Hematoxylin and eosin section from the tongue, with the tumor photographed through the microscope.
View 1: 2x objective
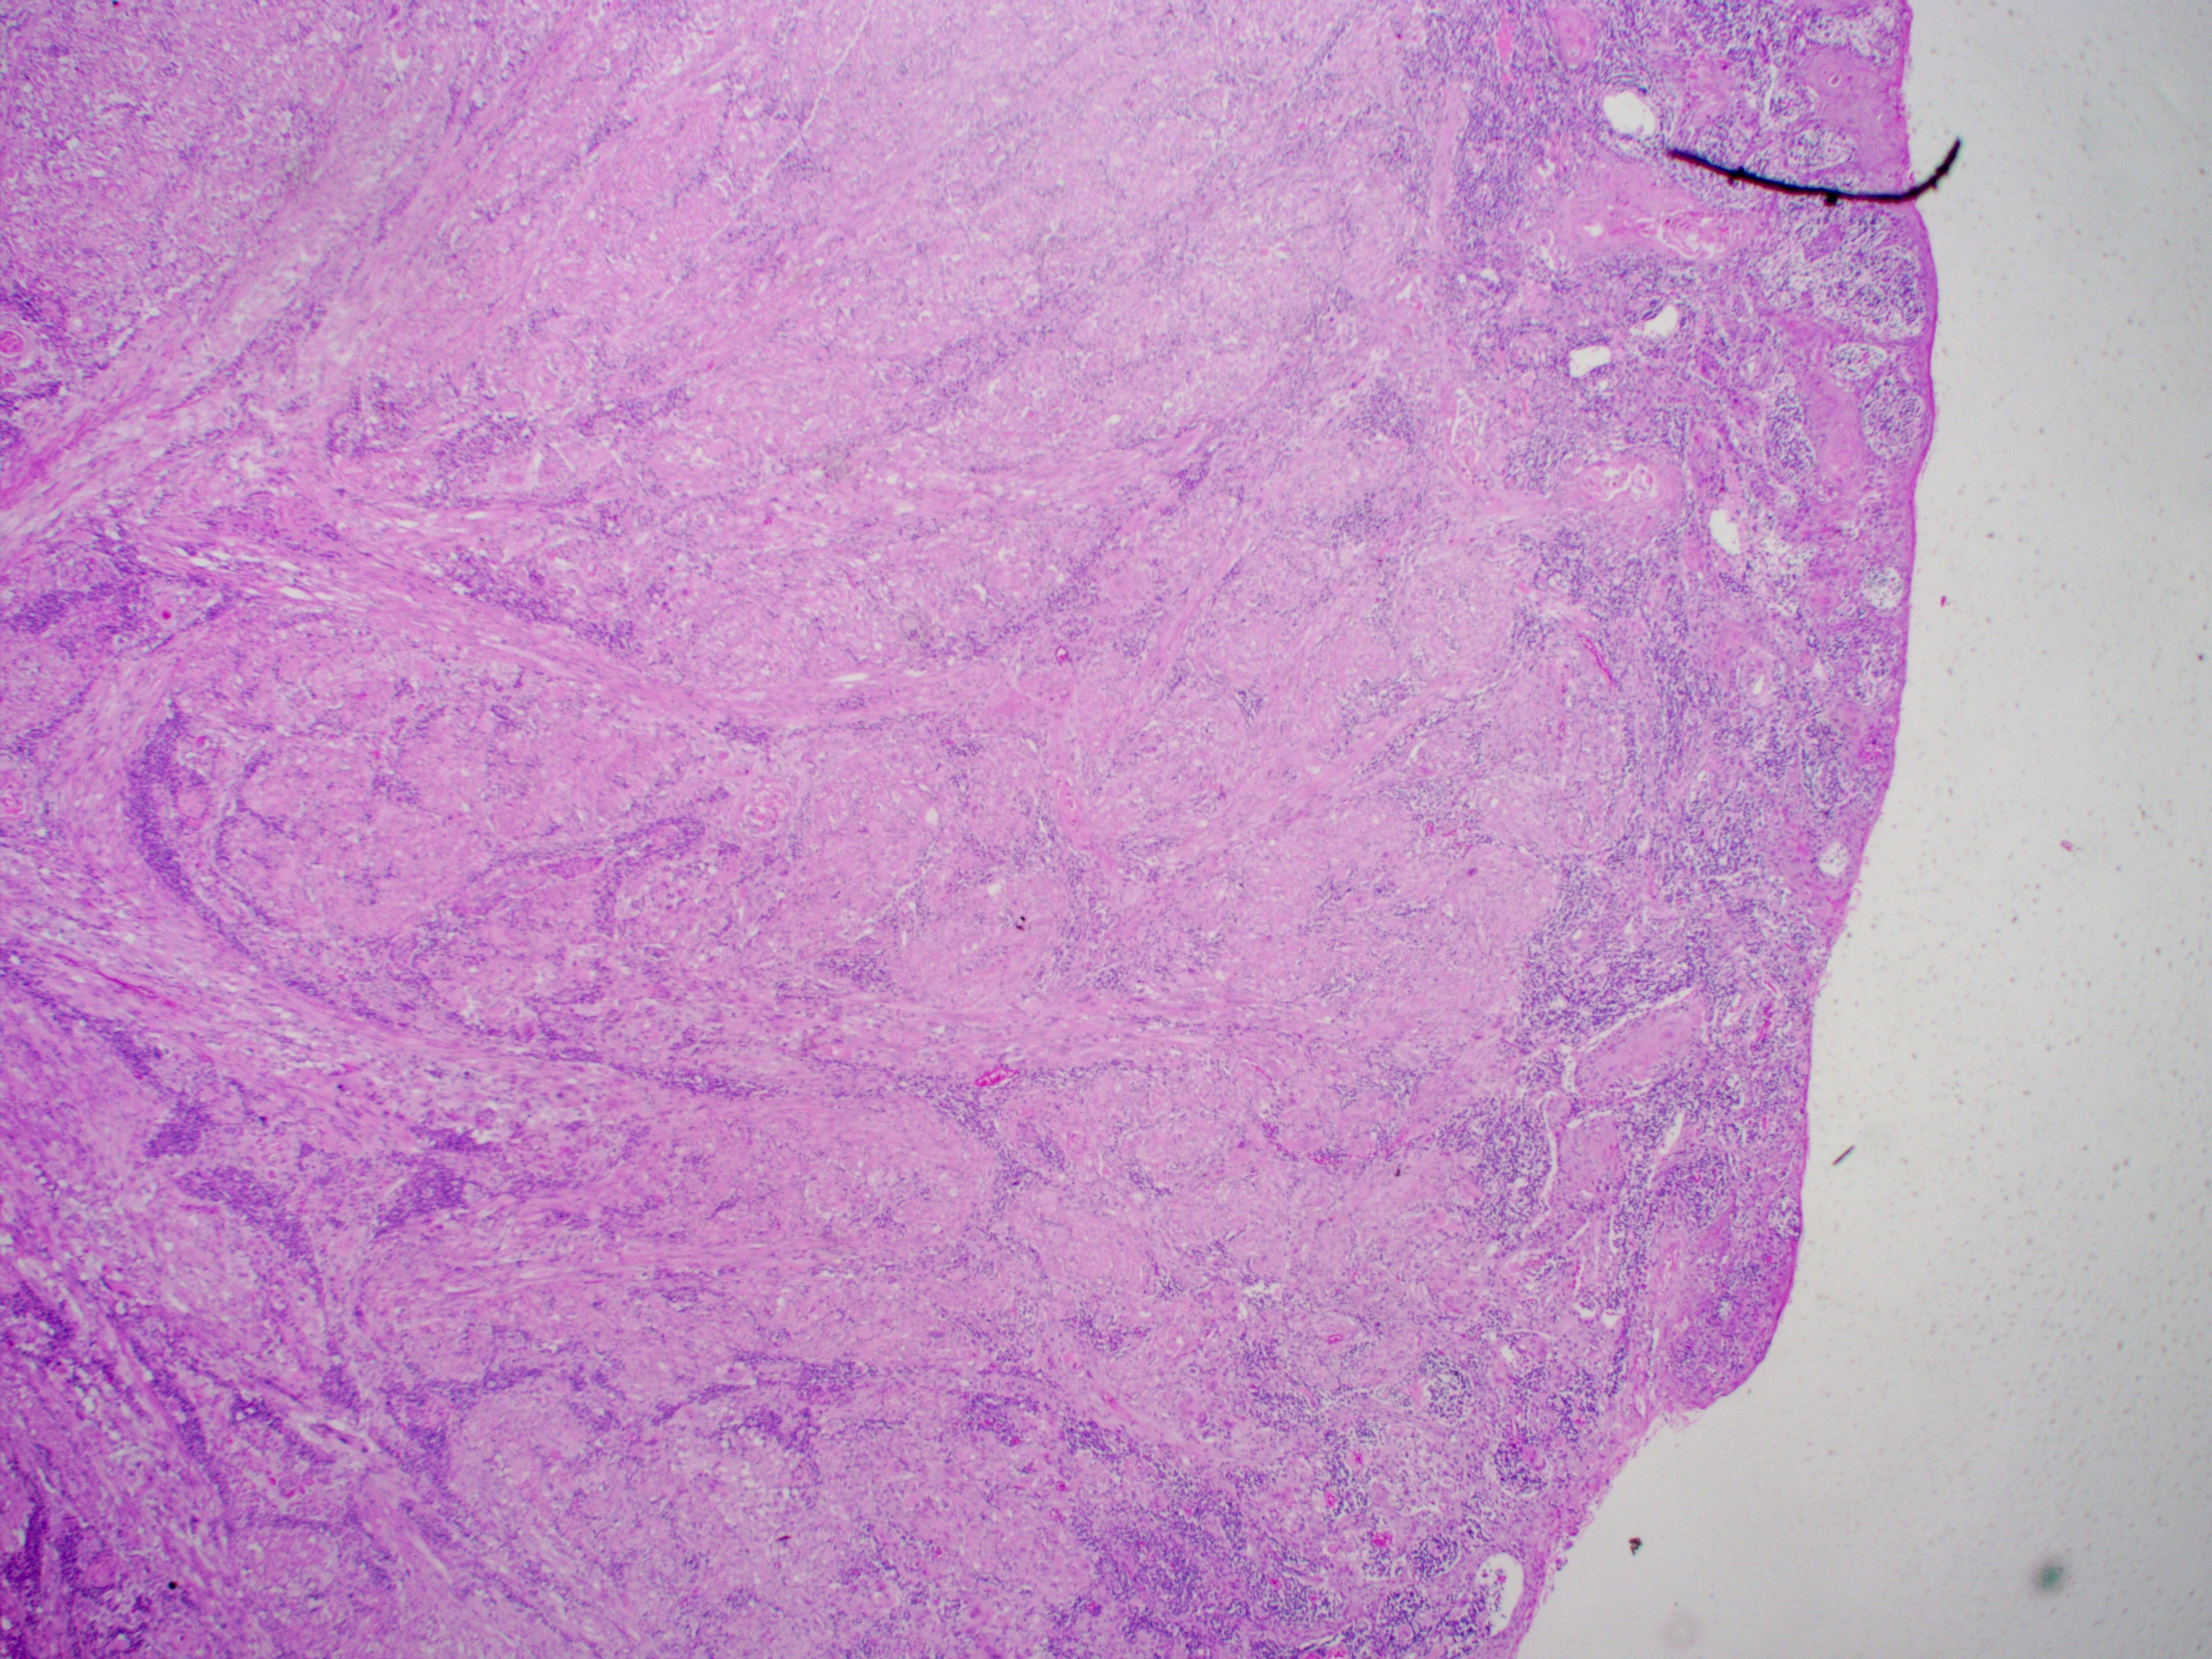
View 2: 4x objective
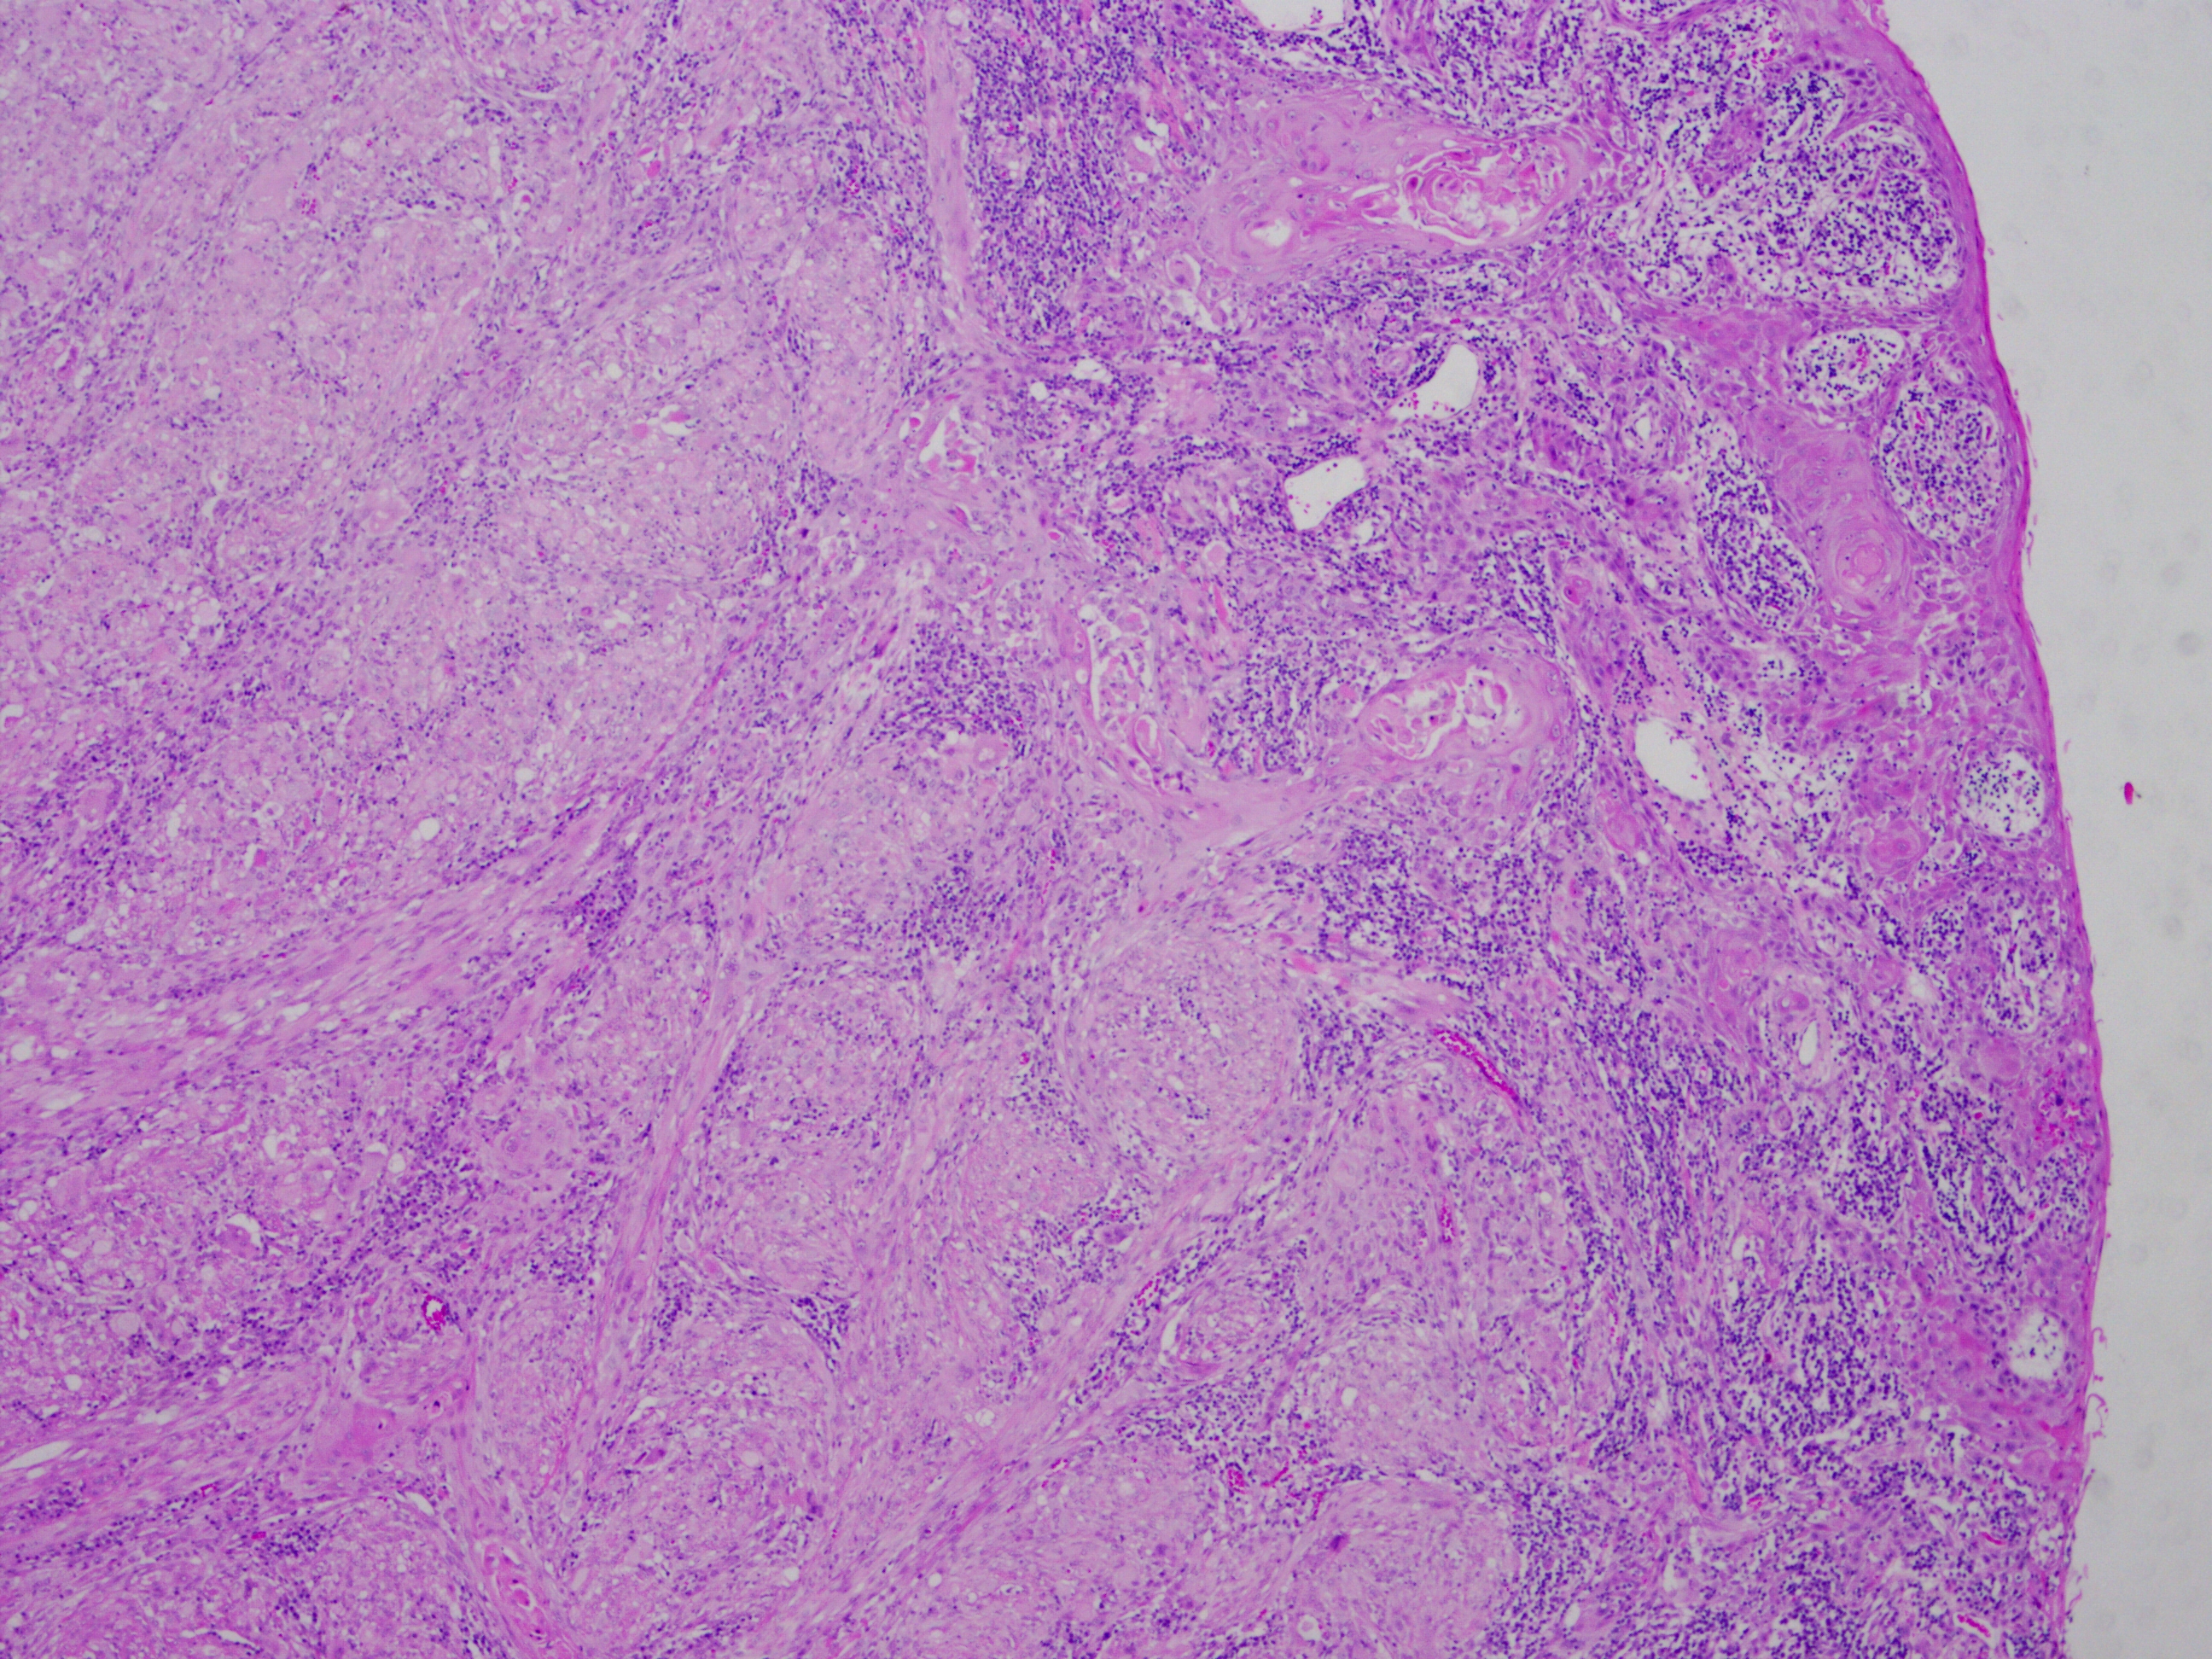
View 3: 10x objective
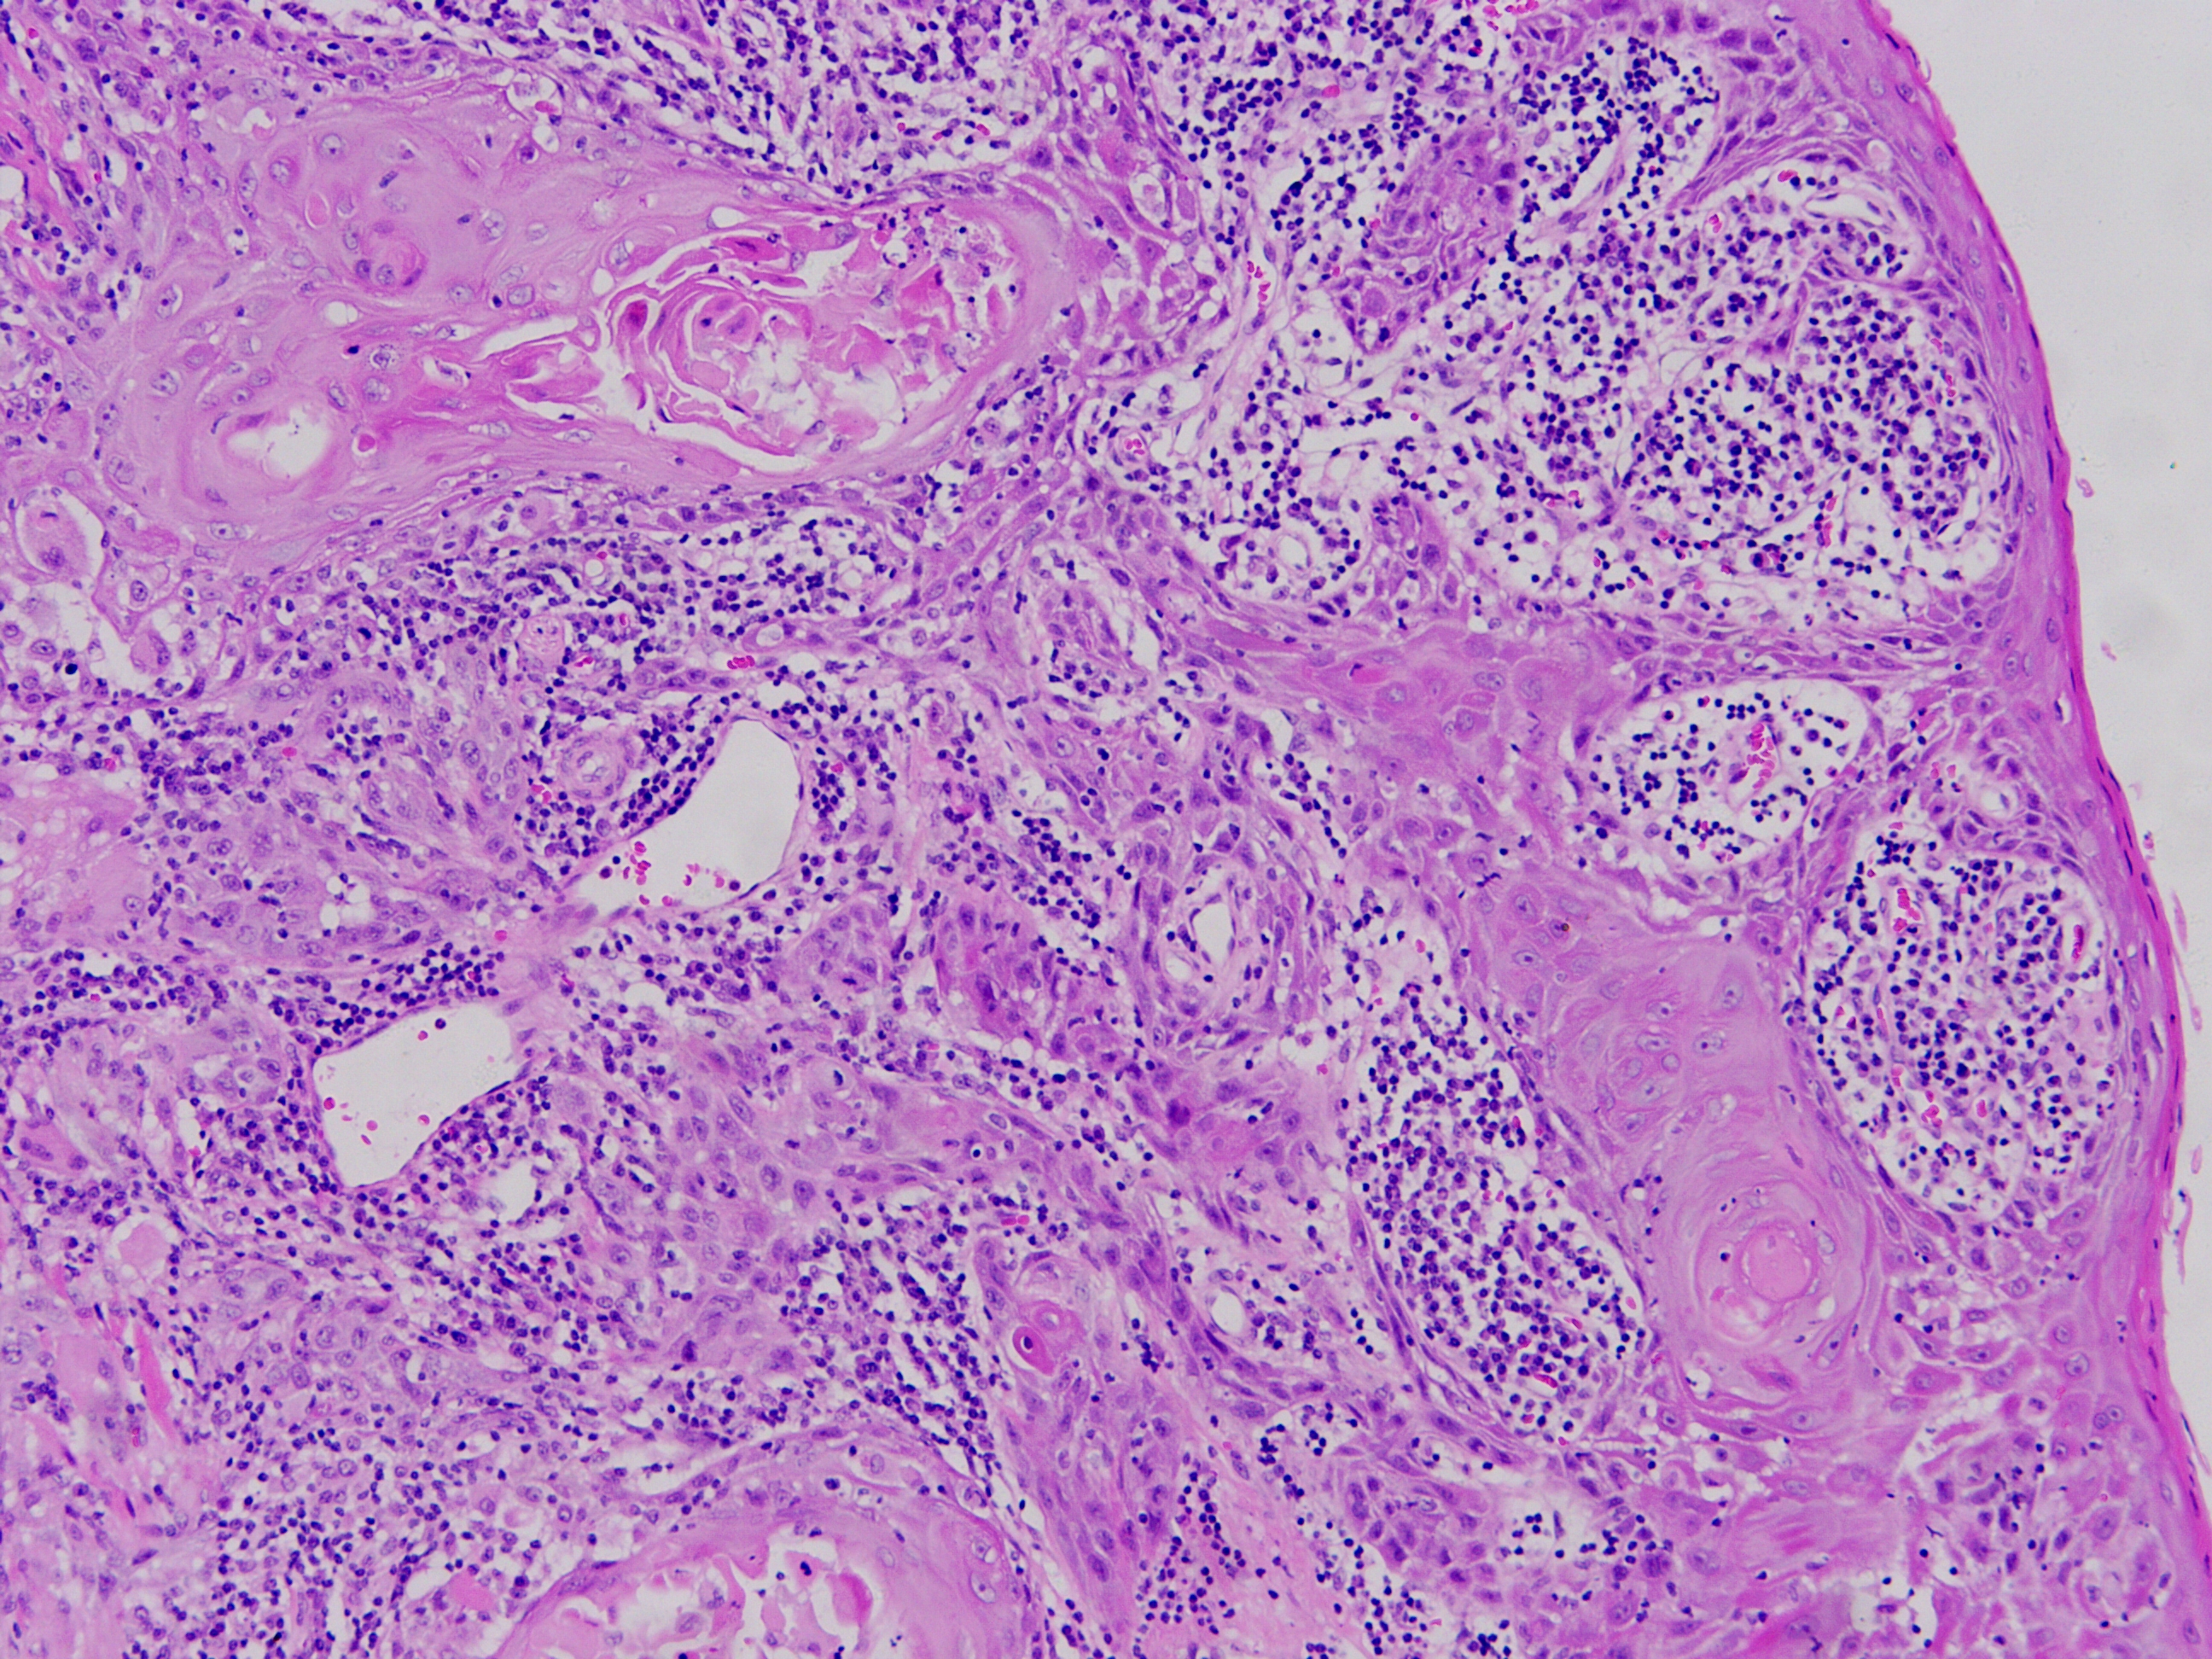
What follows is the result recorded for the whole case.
Diagnosis: squamous cell carcinoma
Histologic grade: moderately differentiated